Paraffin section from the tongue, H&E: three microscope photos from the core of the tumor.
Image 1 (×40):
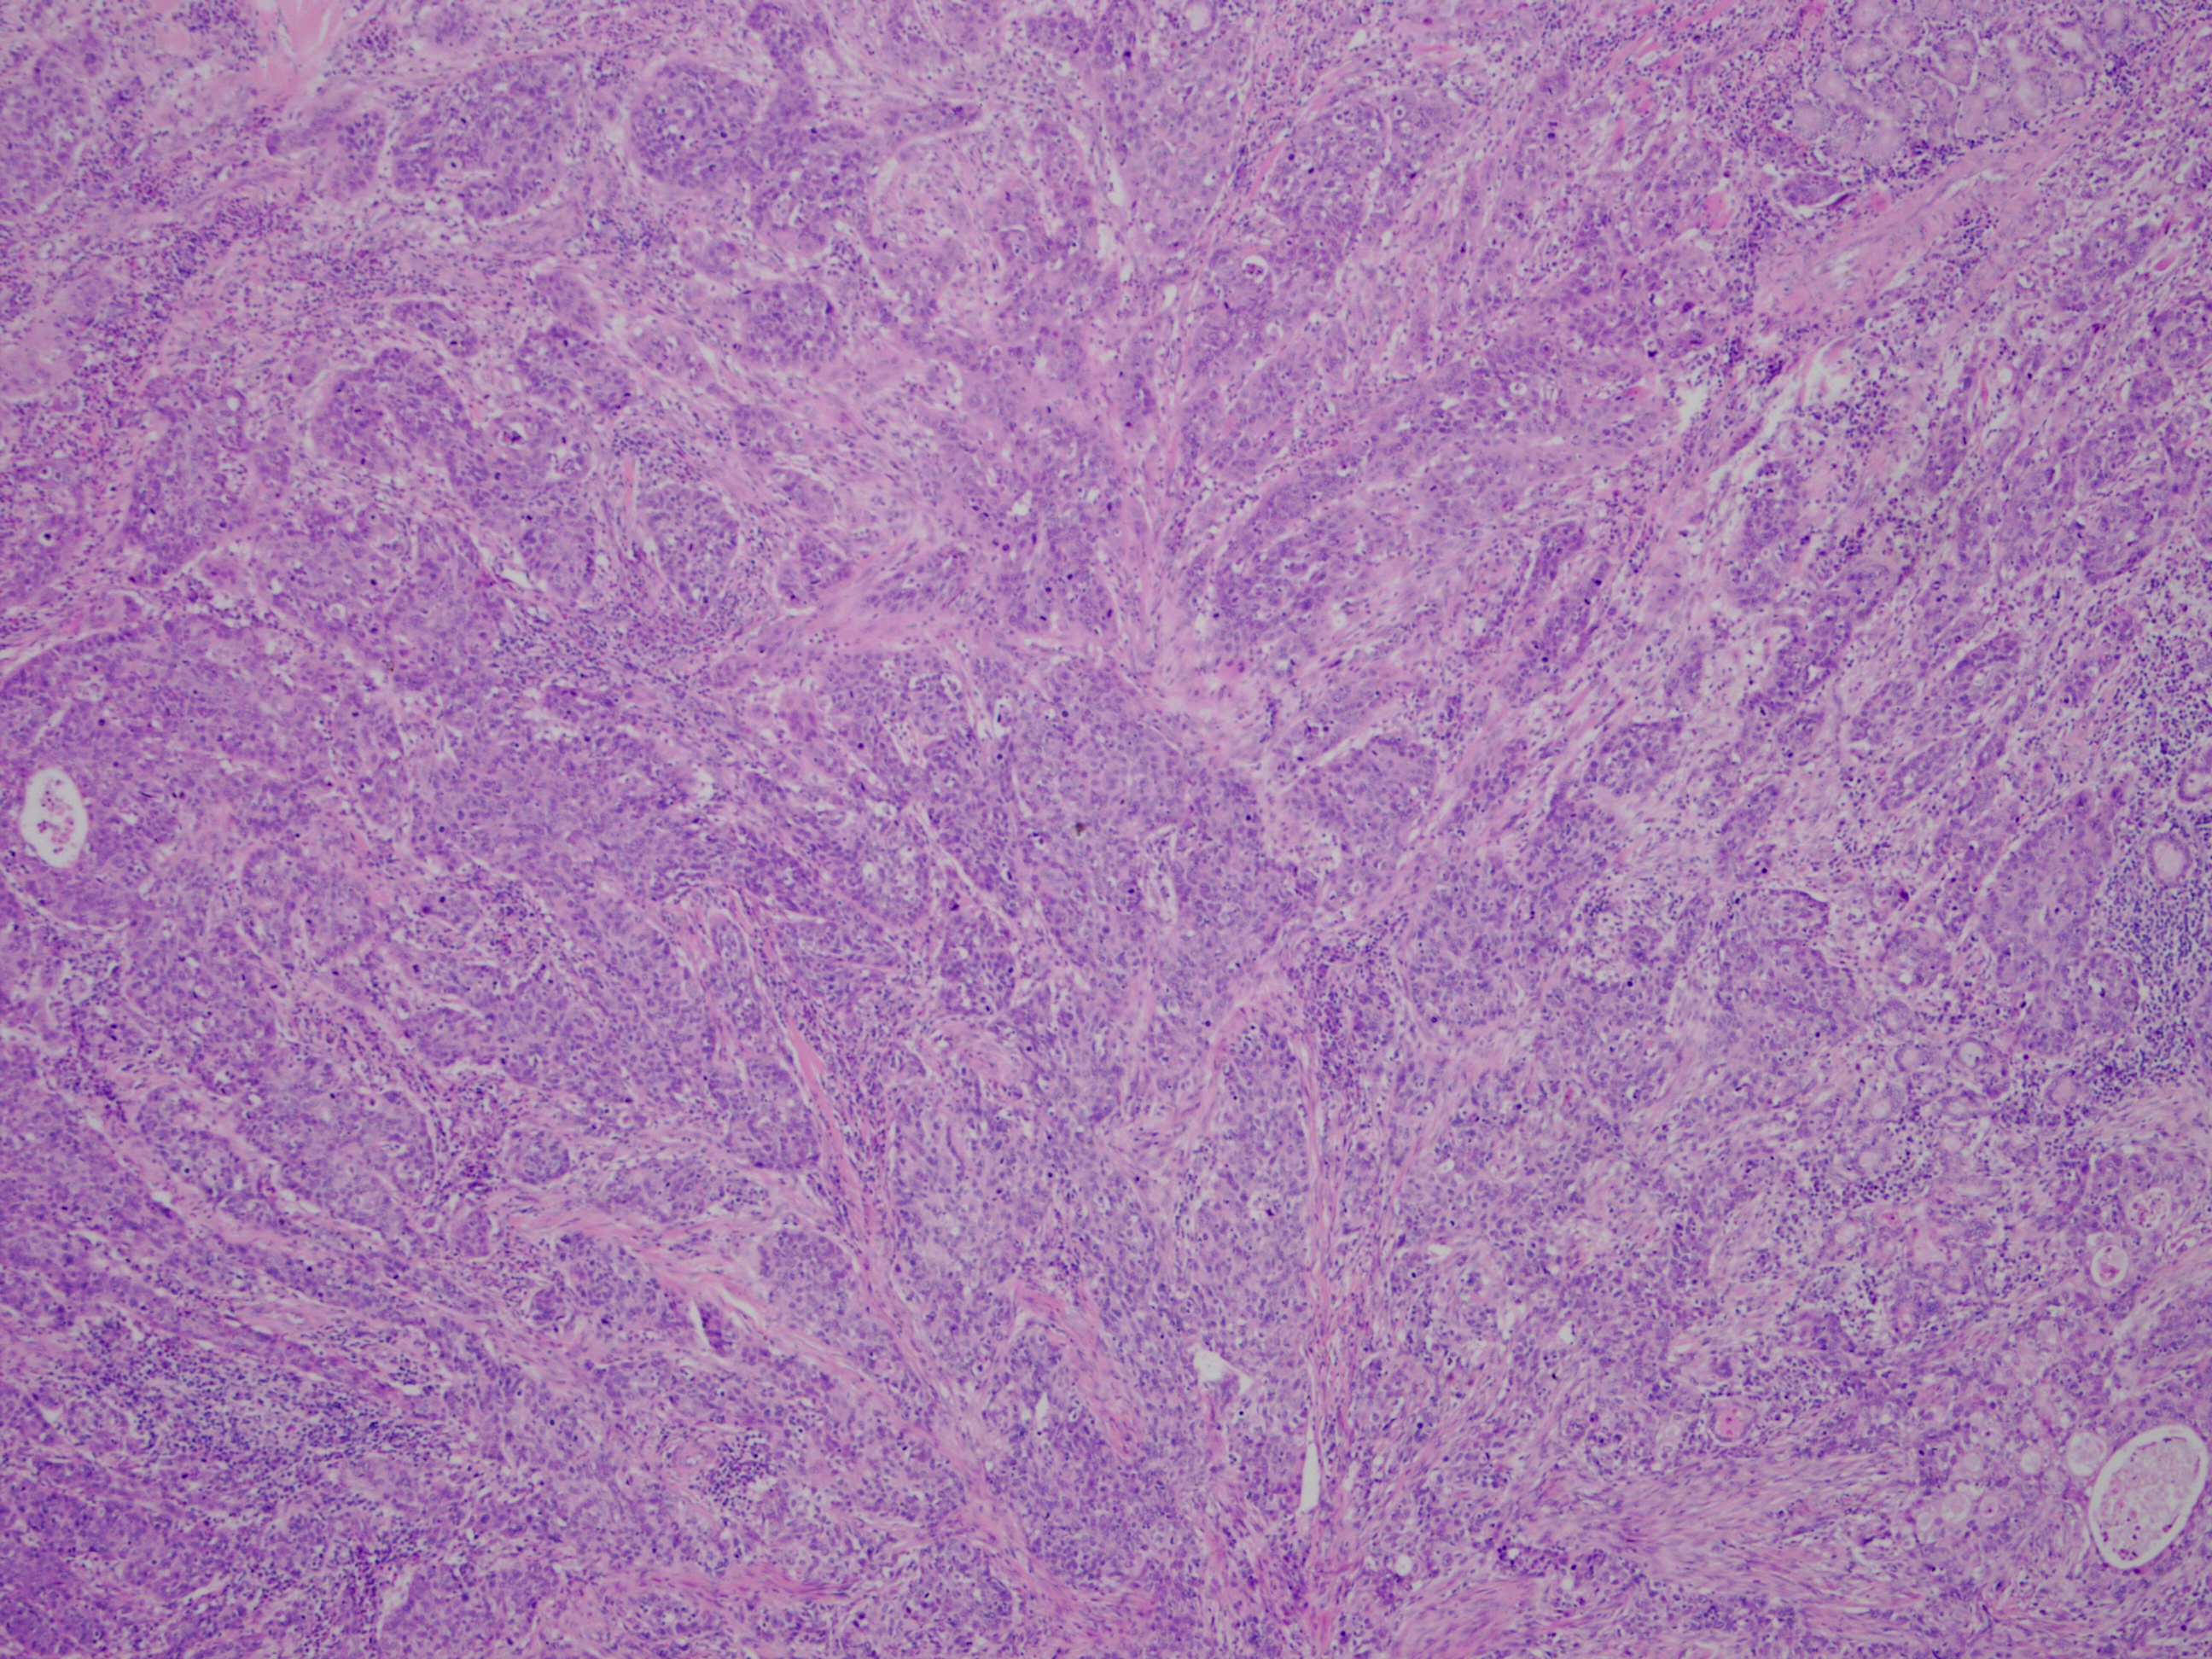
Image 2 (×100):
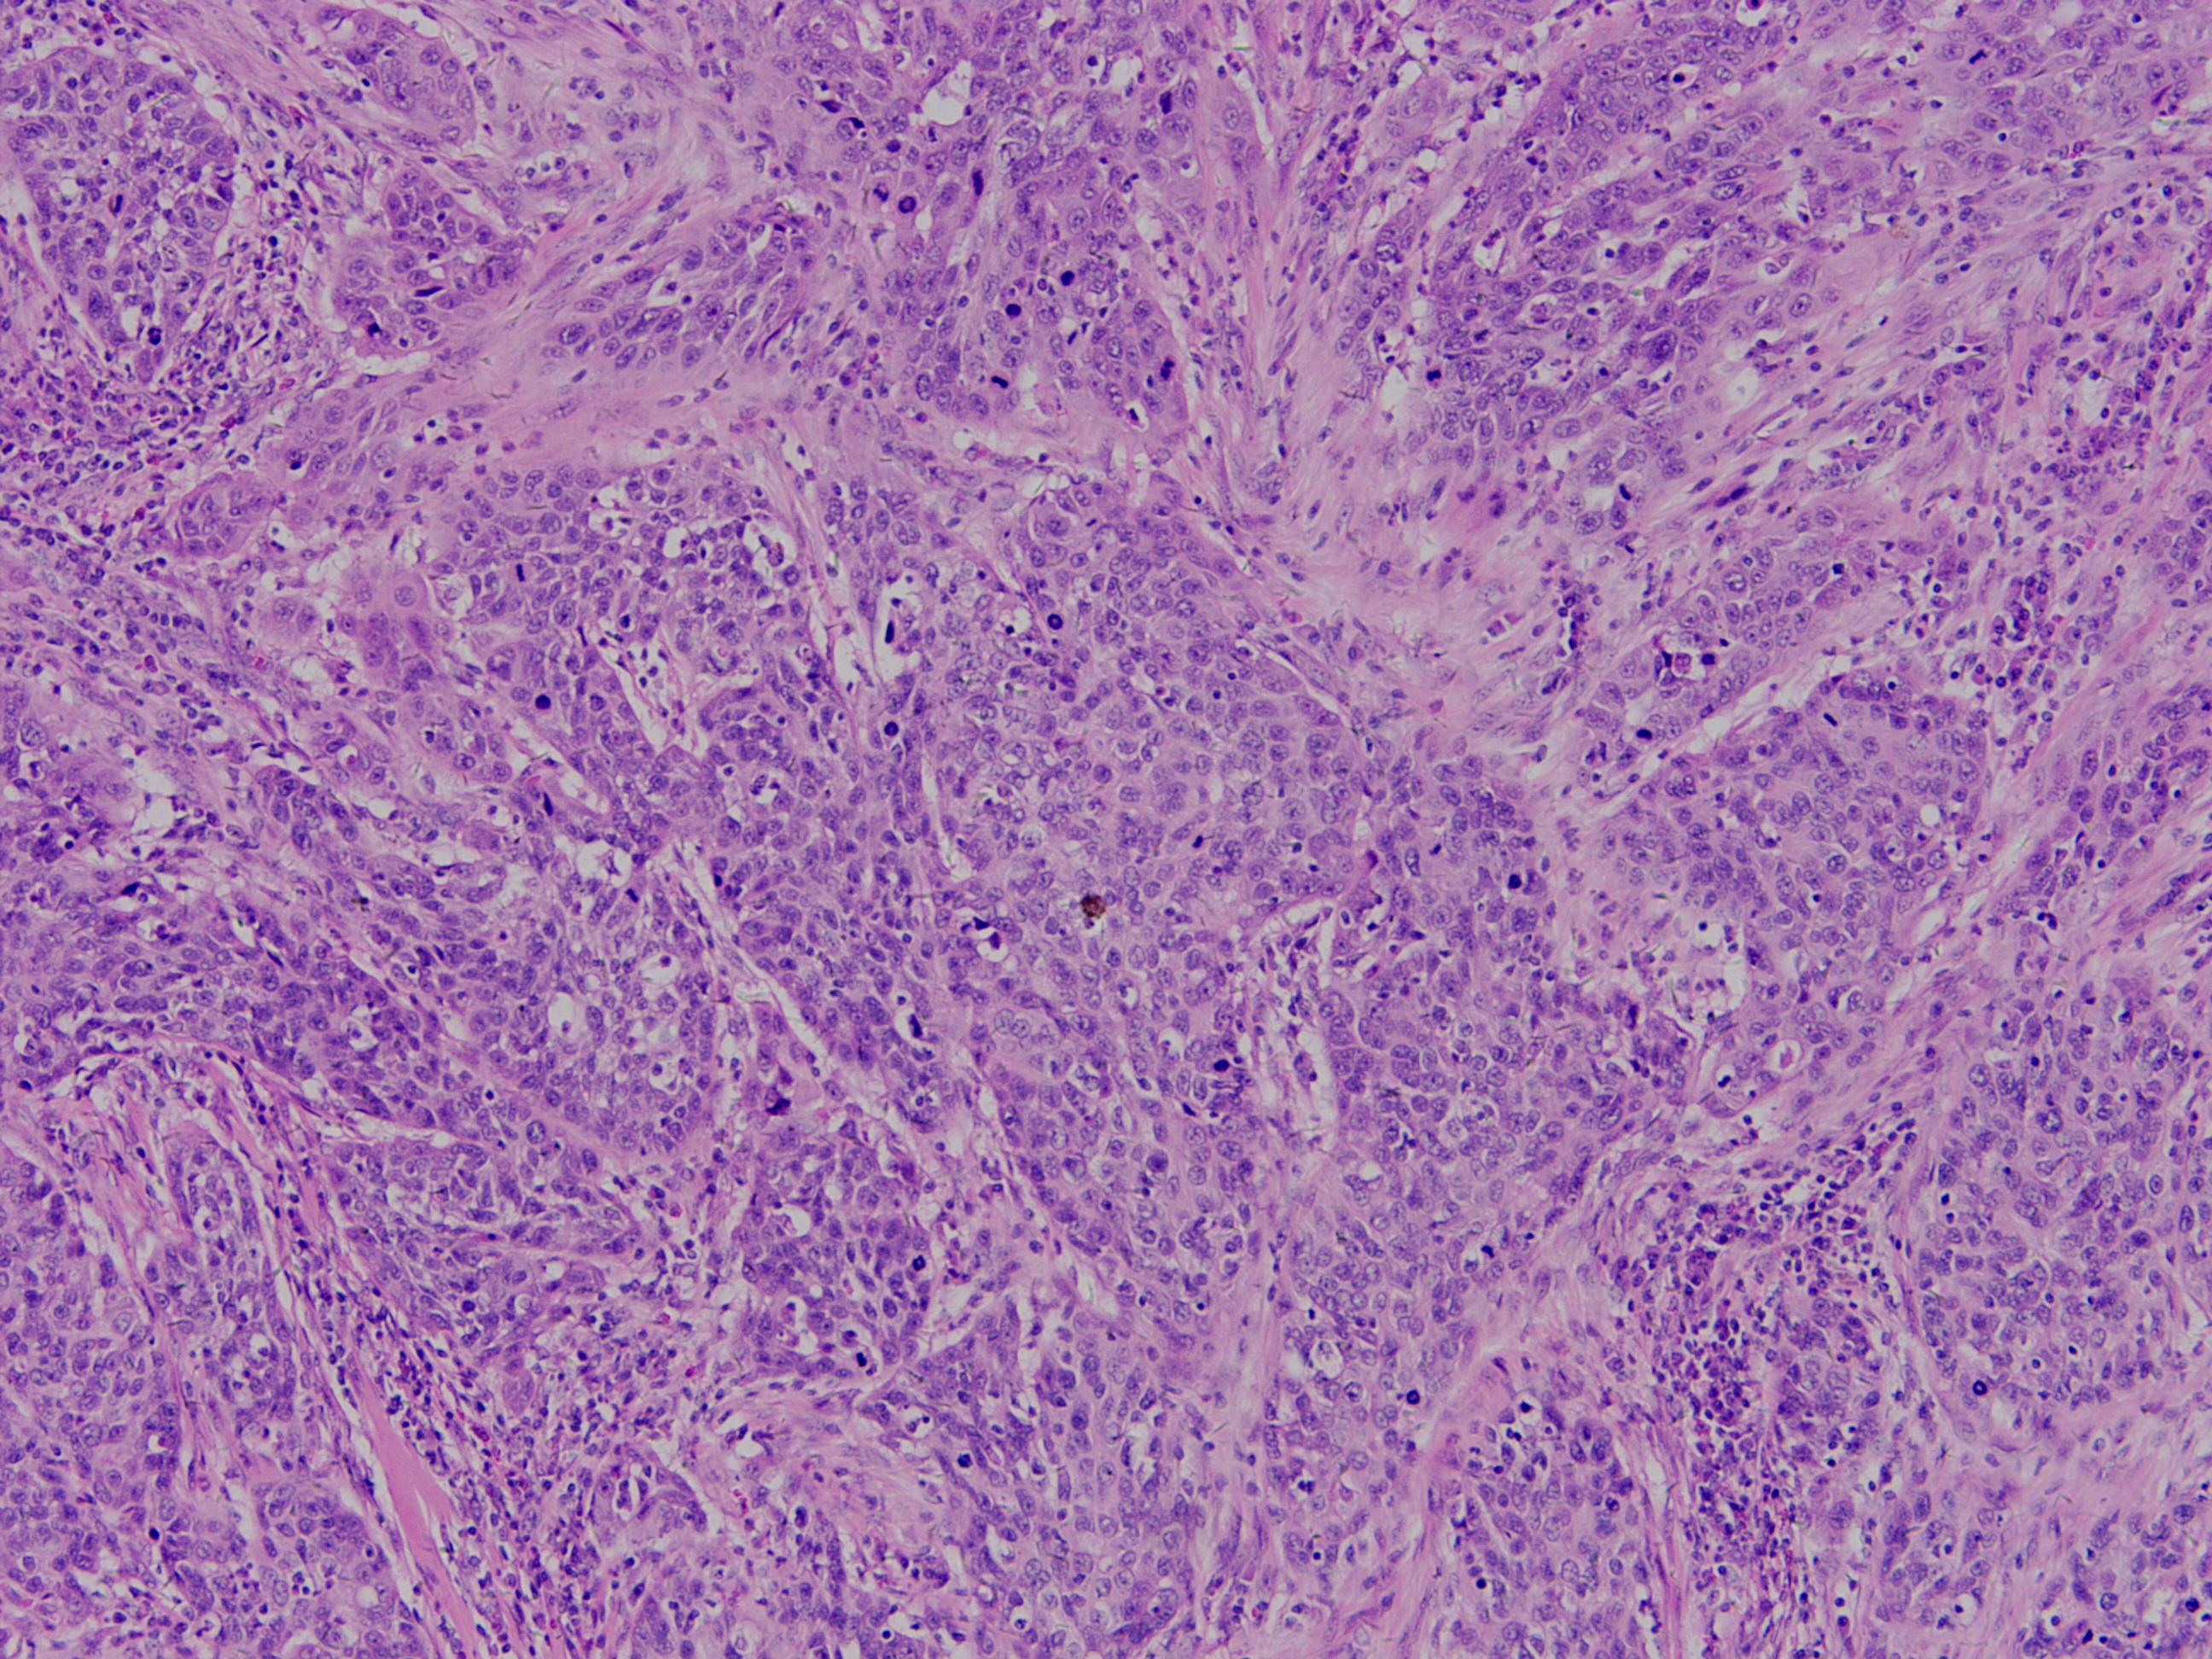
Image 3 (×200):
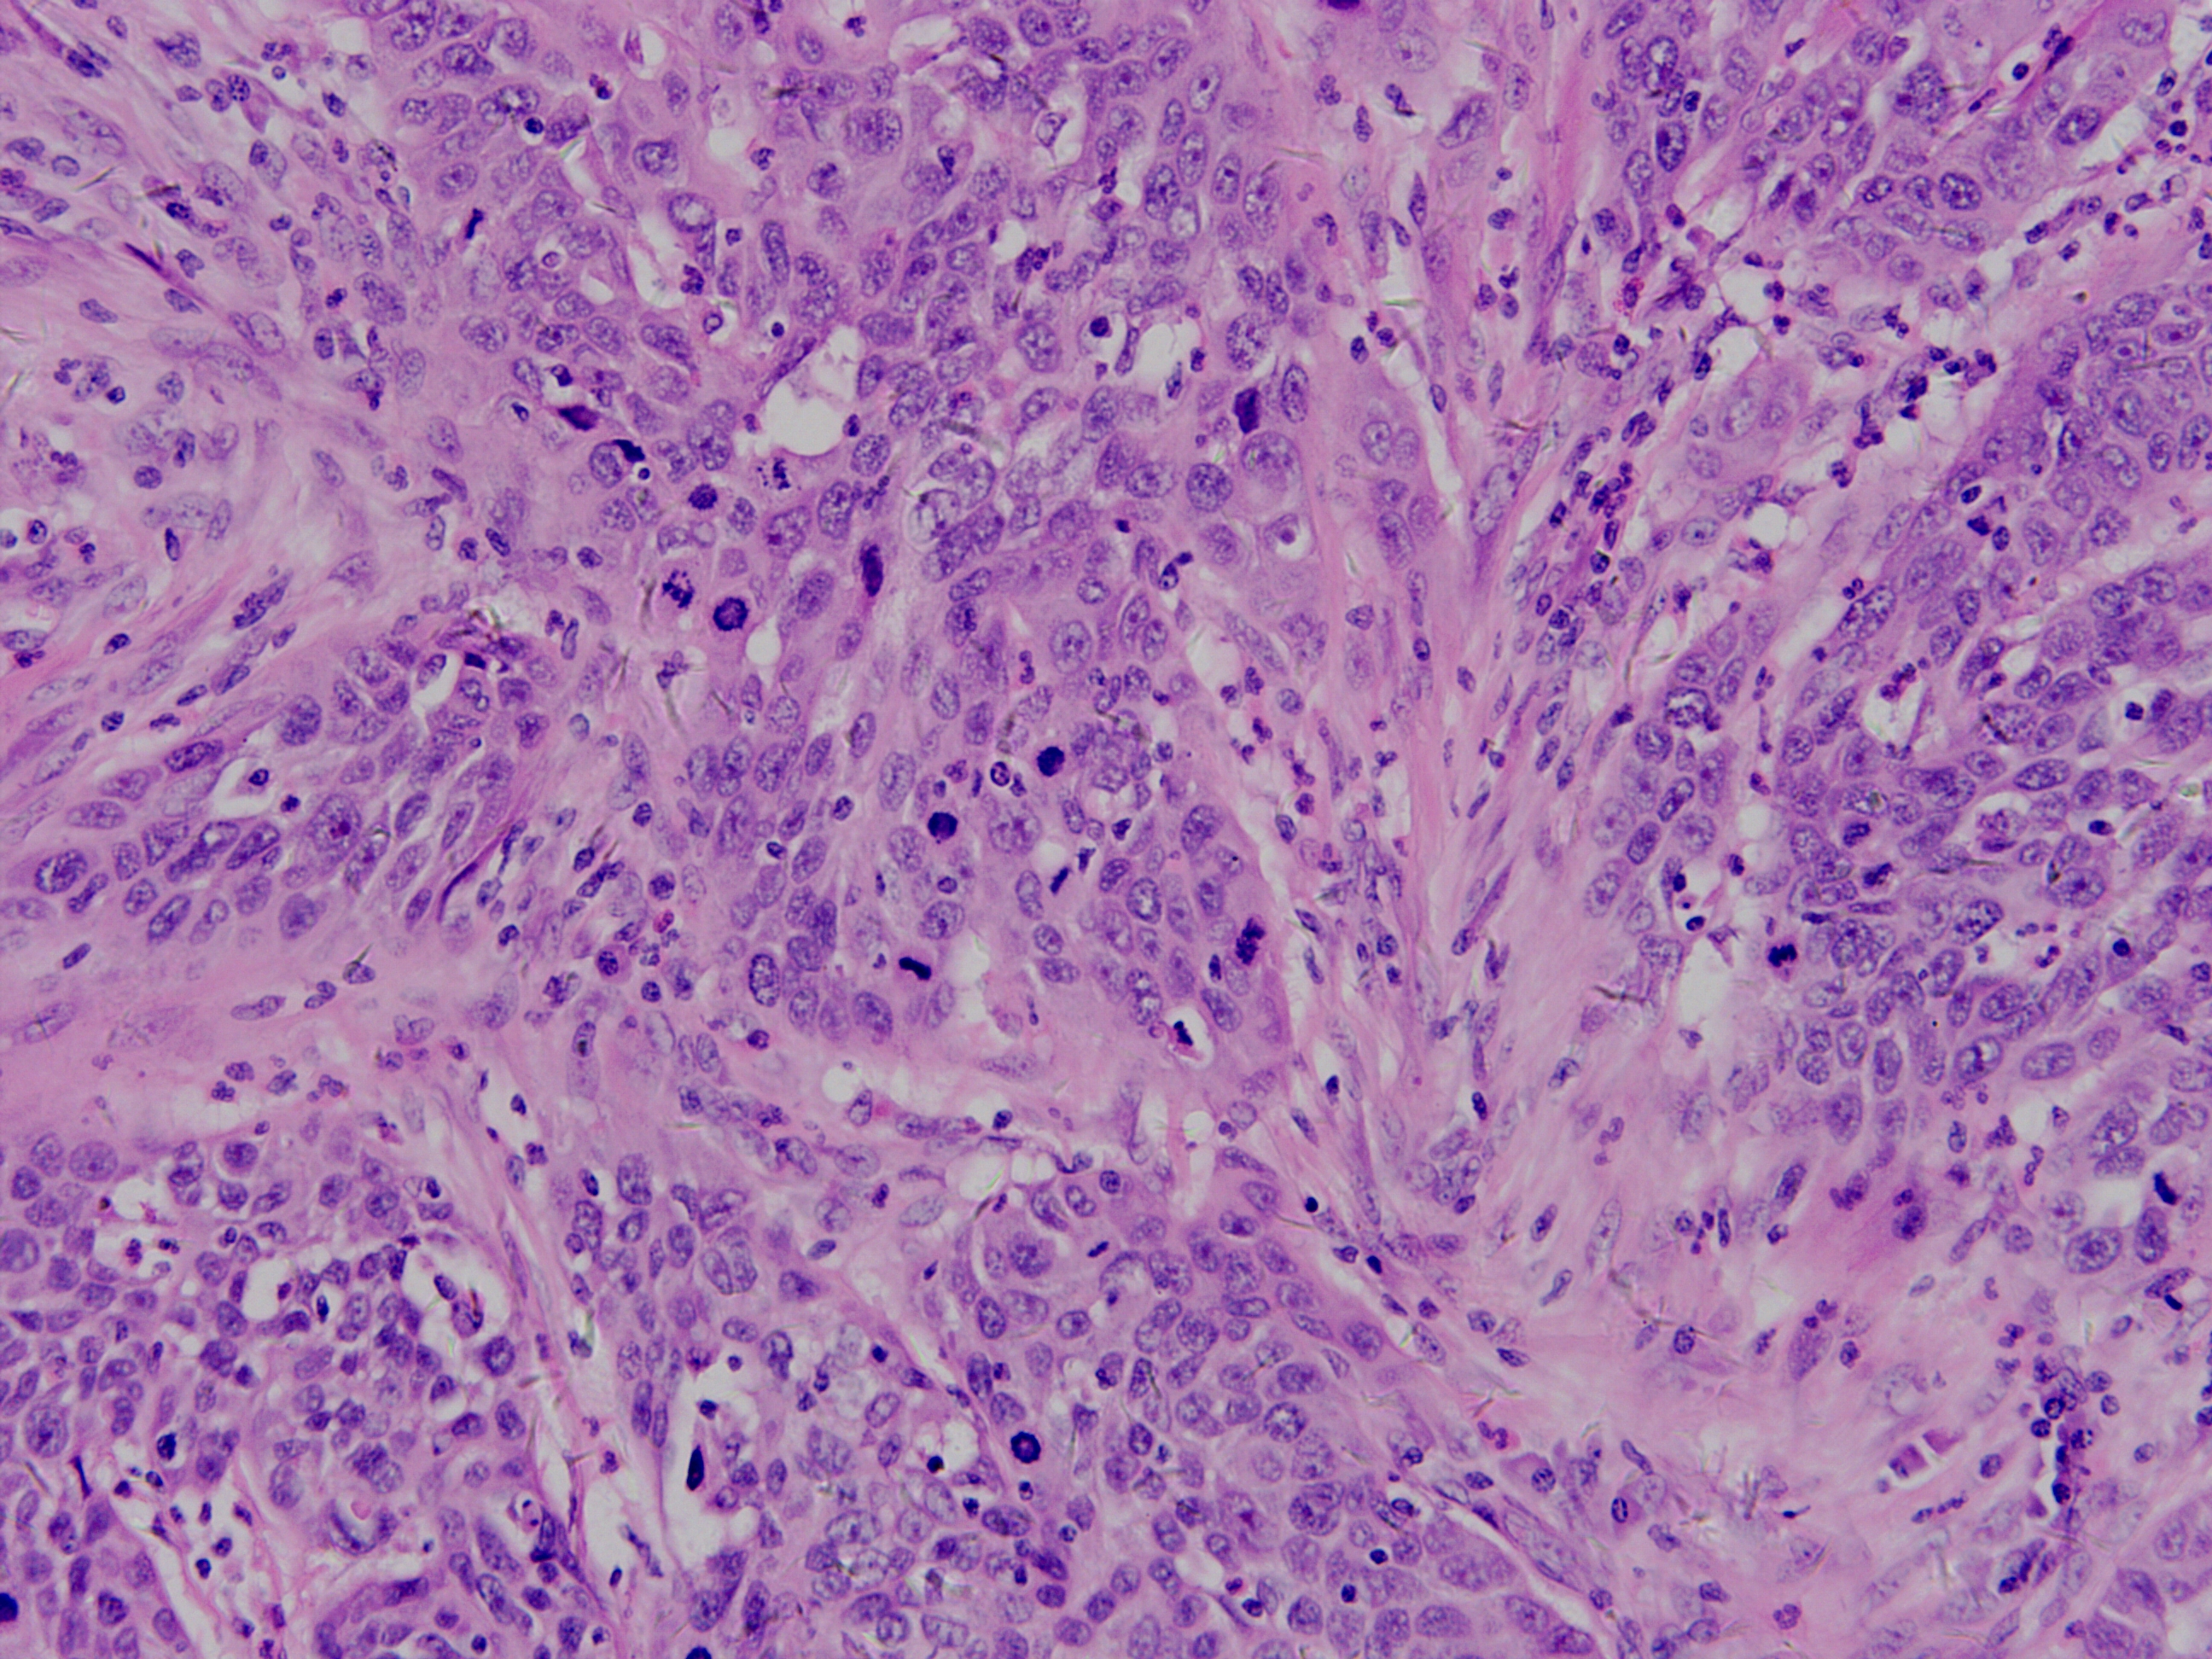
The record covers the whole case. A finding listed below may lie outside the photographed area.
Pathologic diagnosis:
Poorly differentiated squamous cell carcinoma (G3).
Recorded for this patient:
The record notes lymph node metastasis. The record does not list vascular invasion or perineural invasion. The surgical margin was negative.